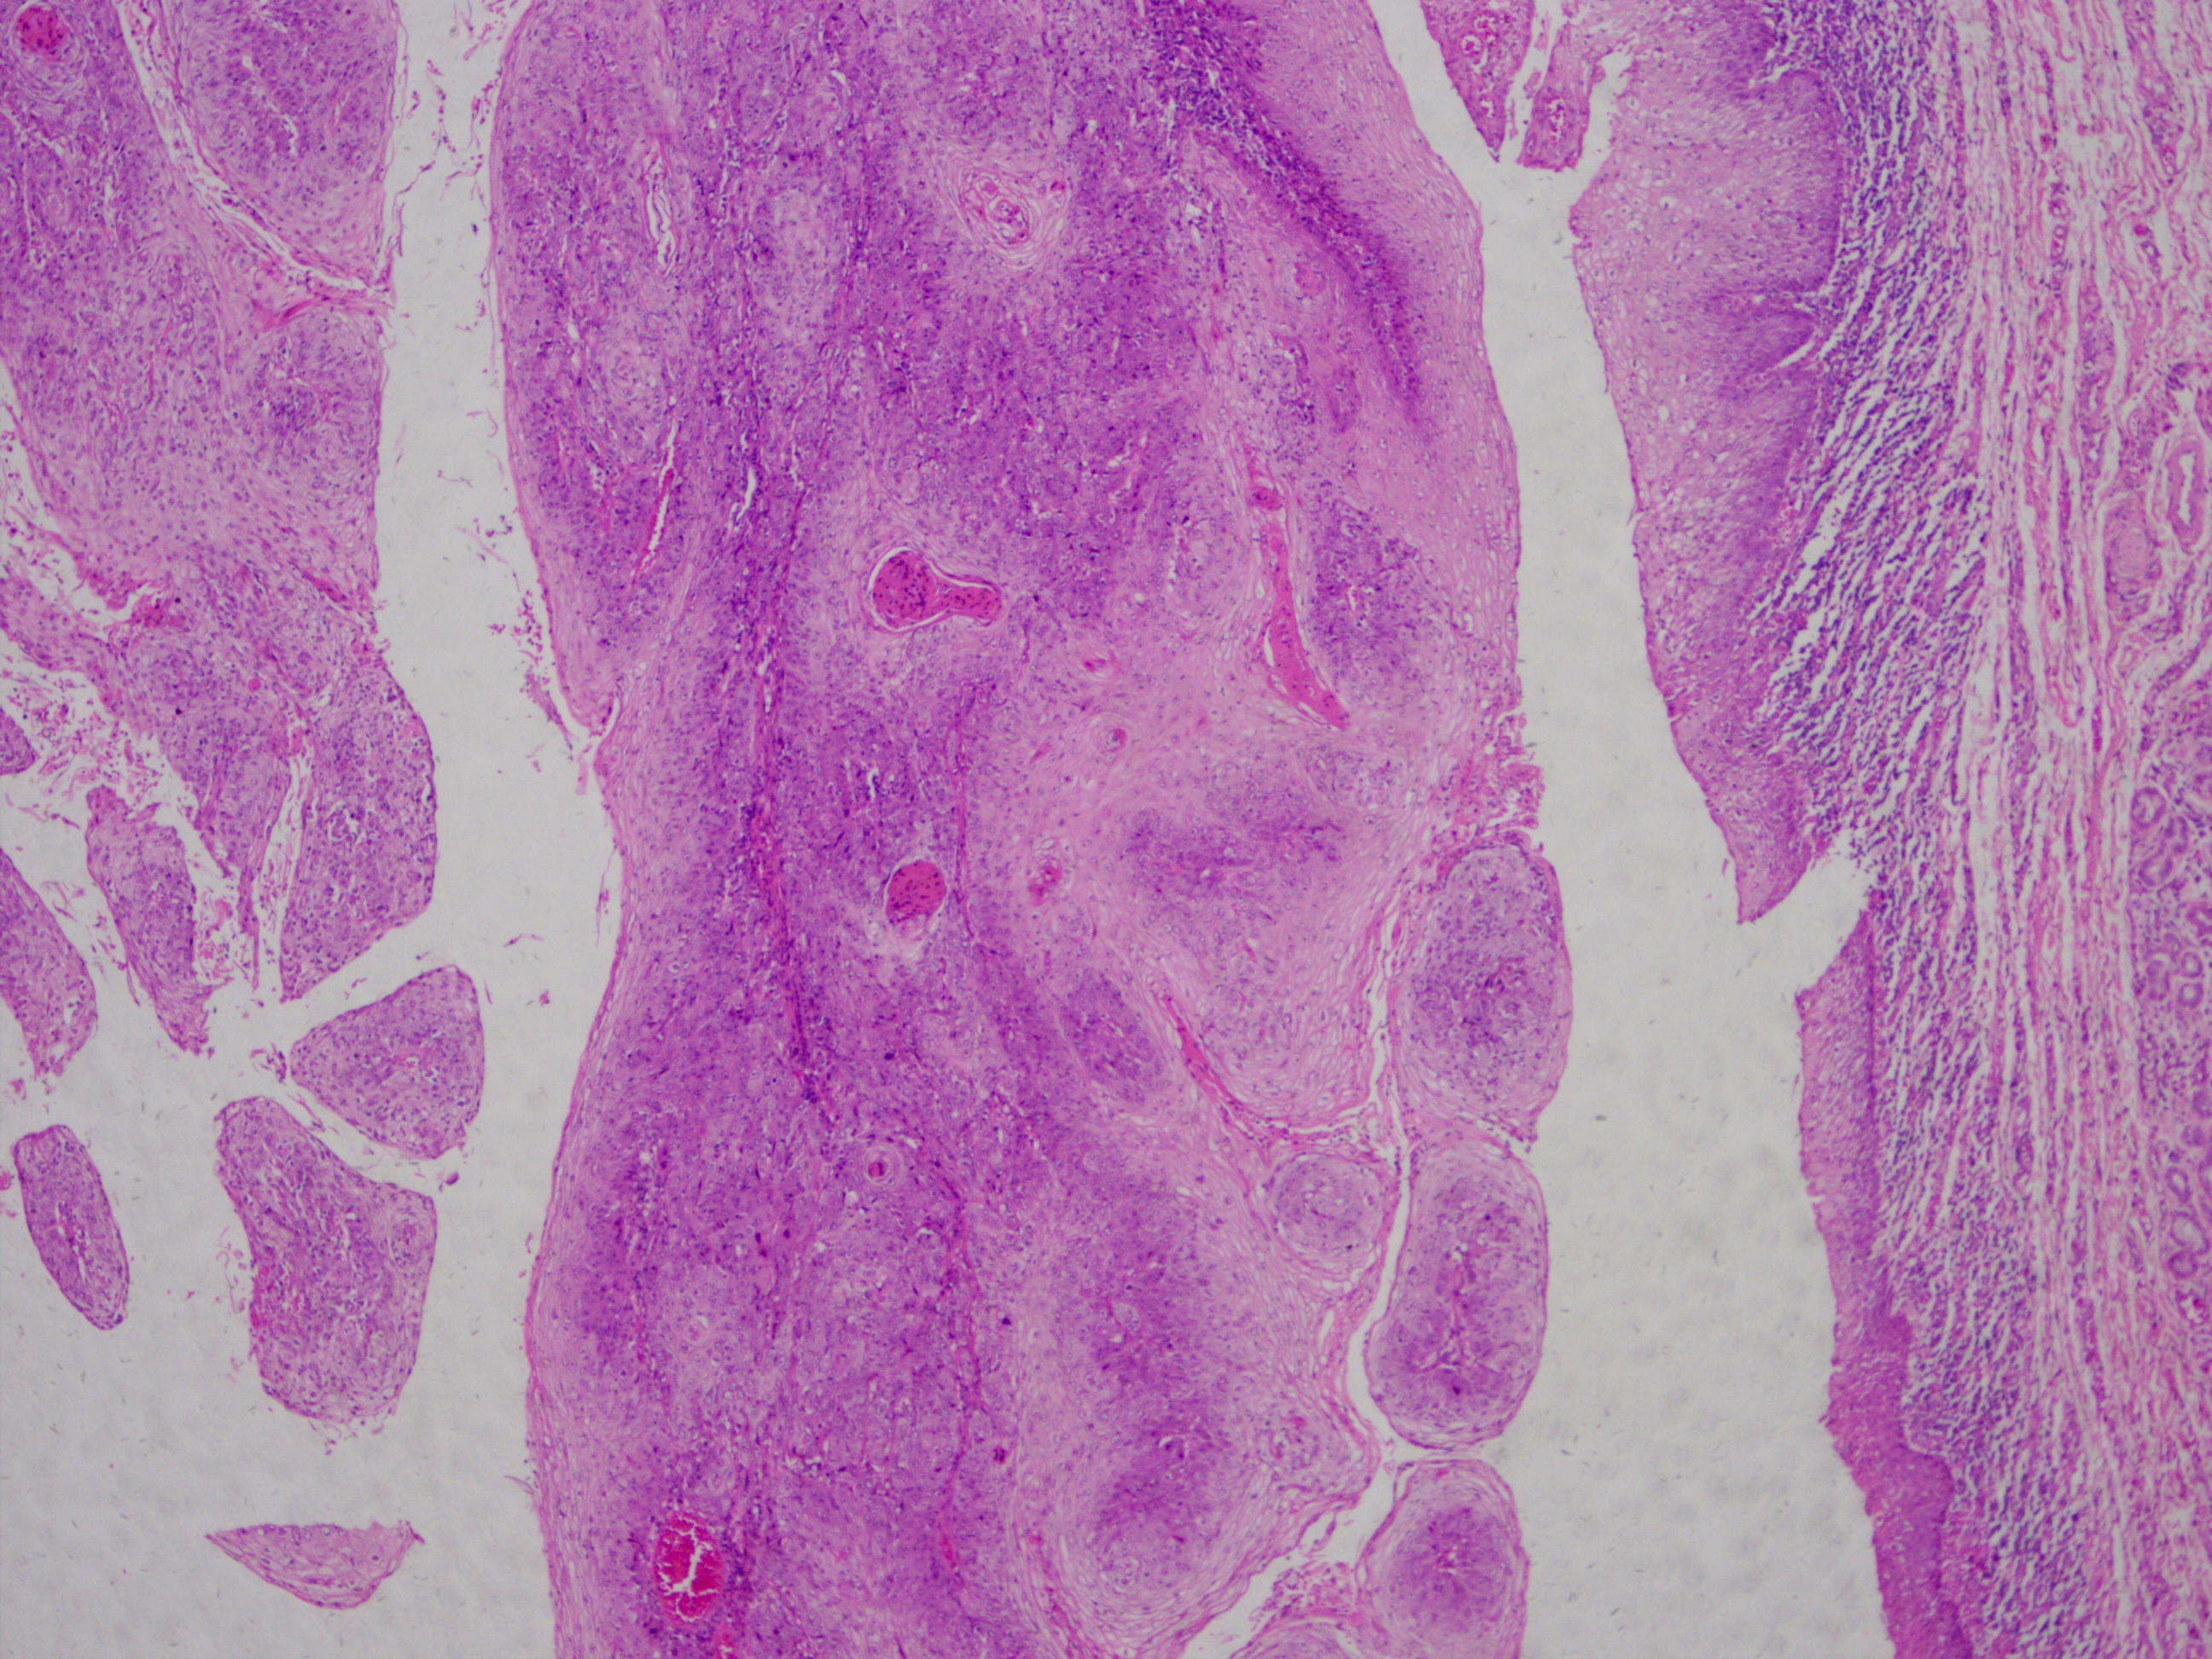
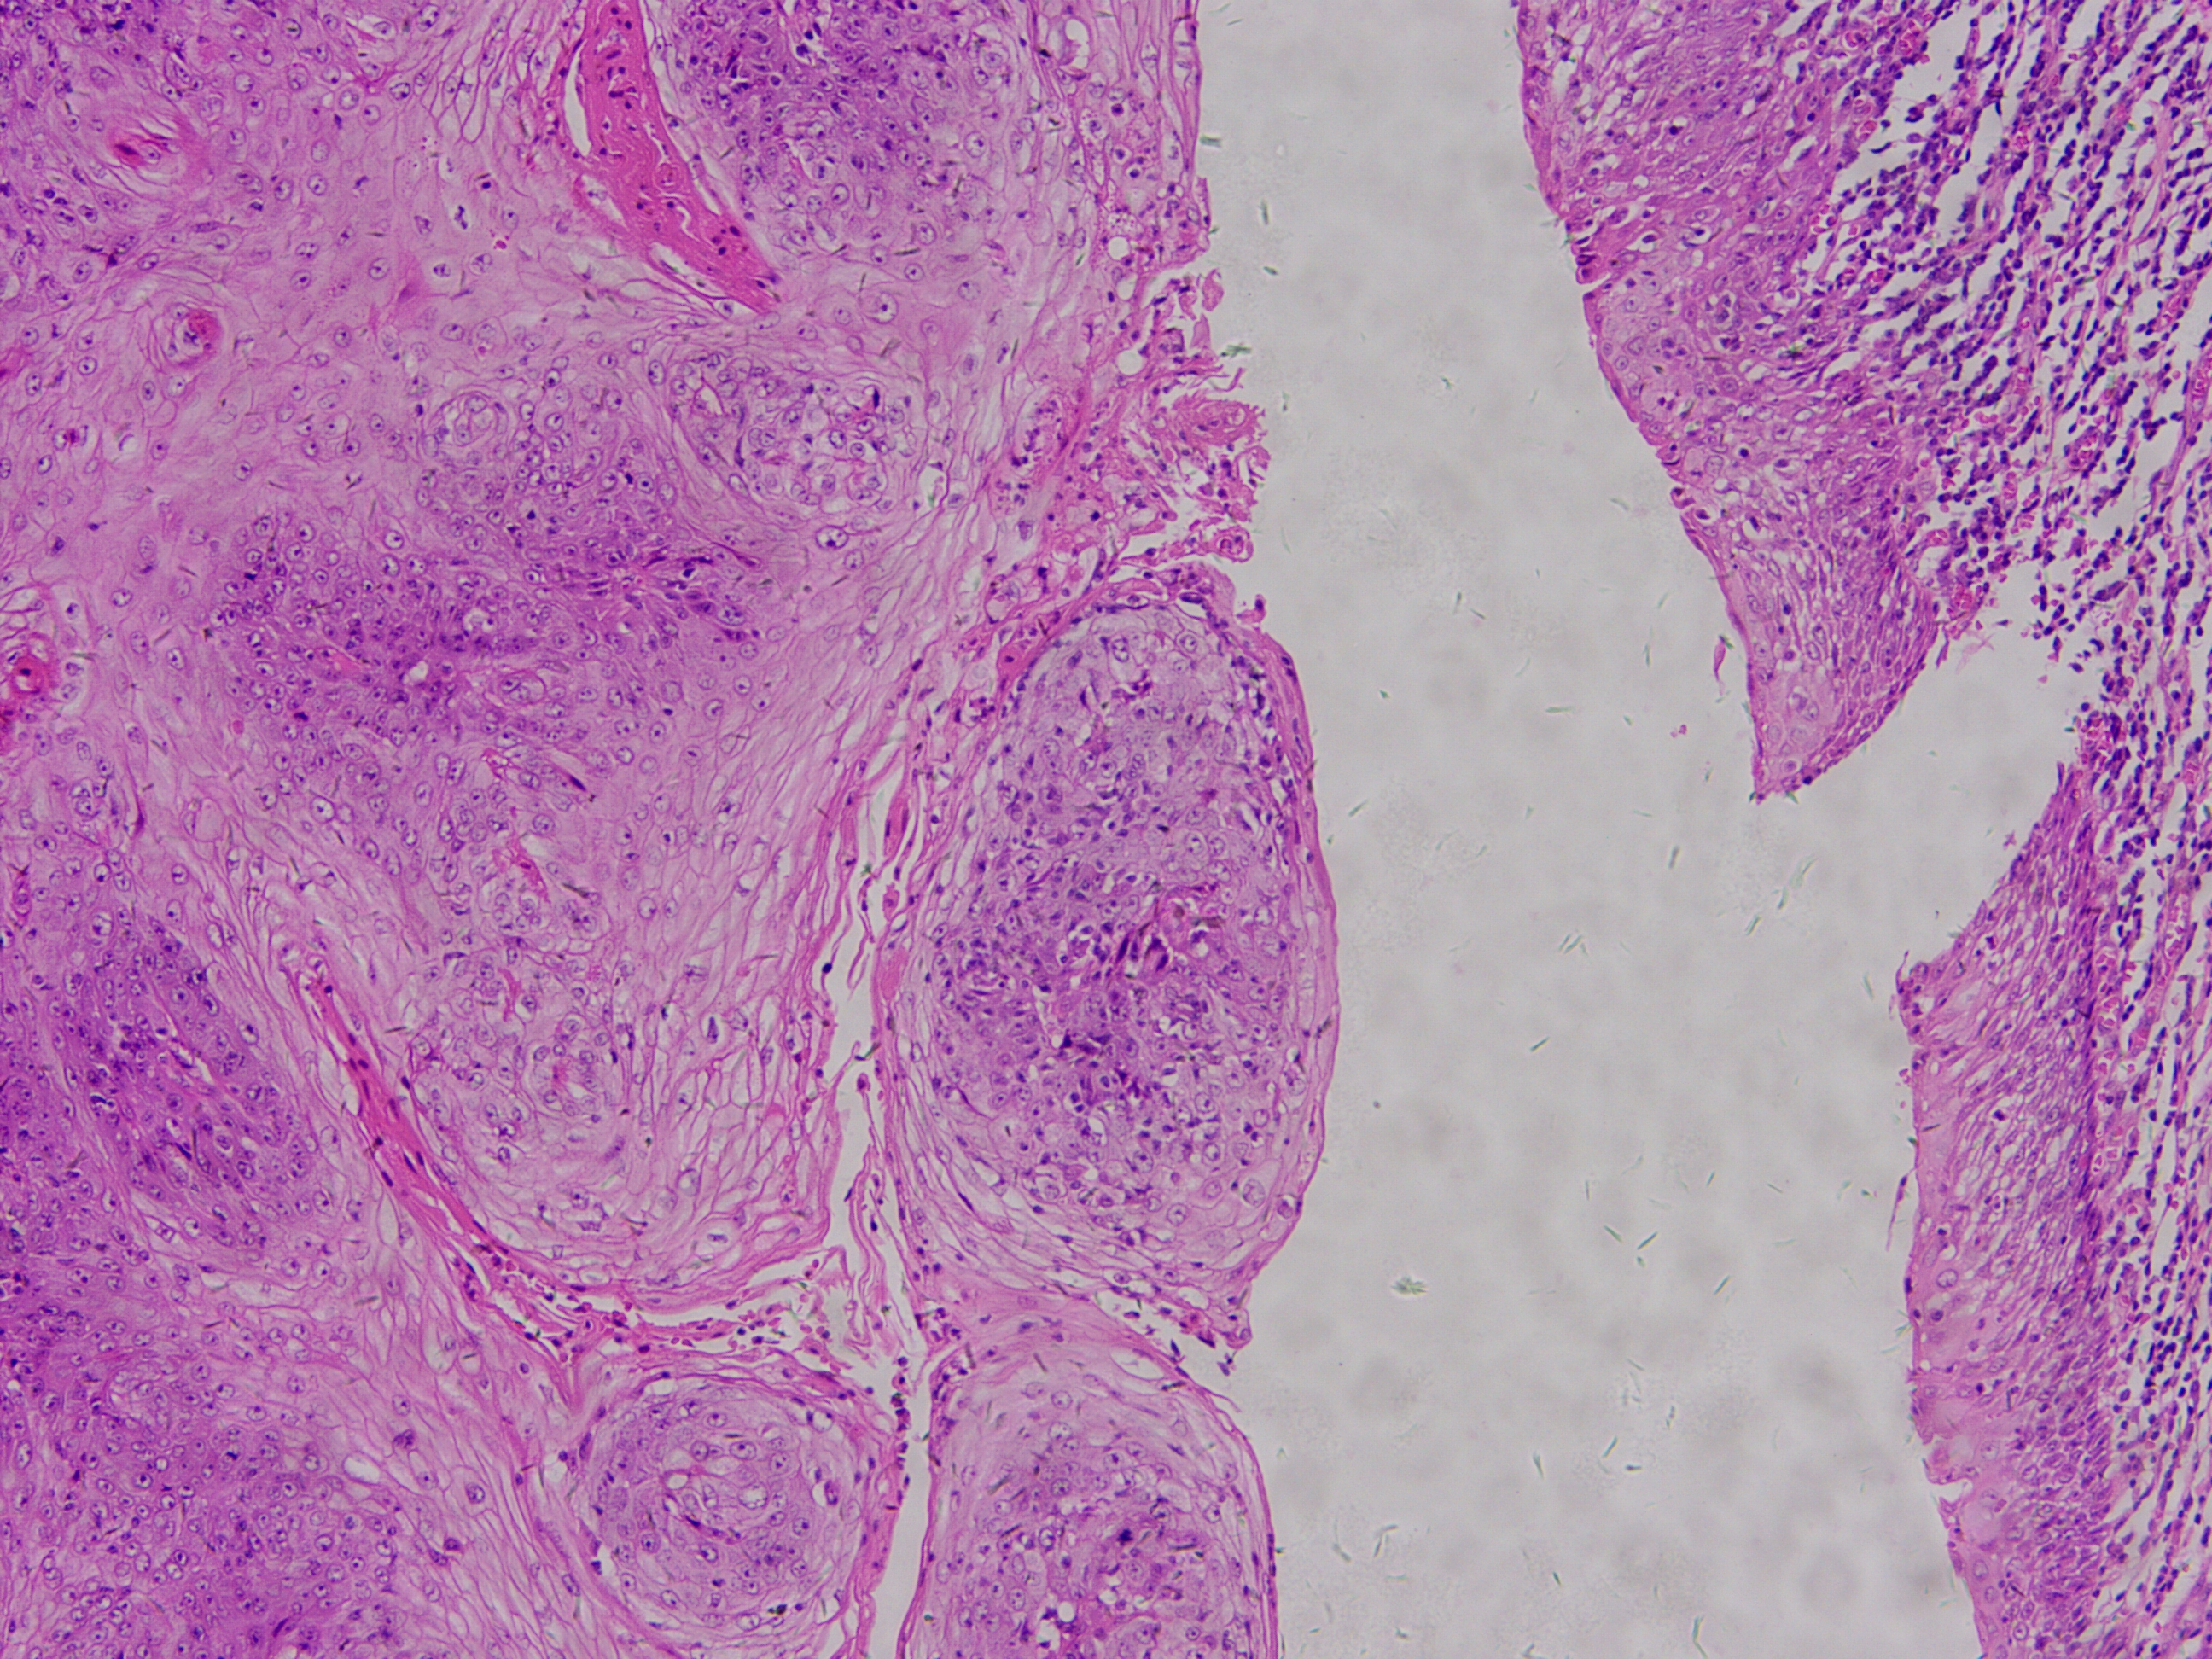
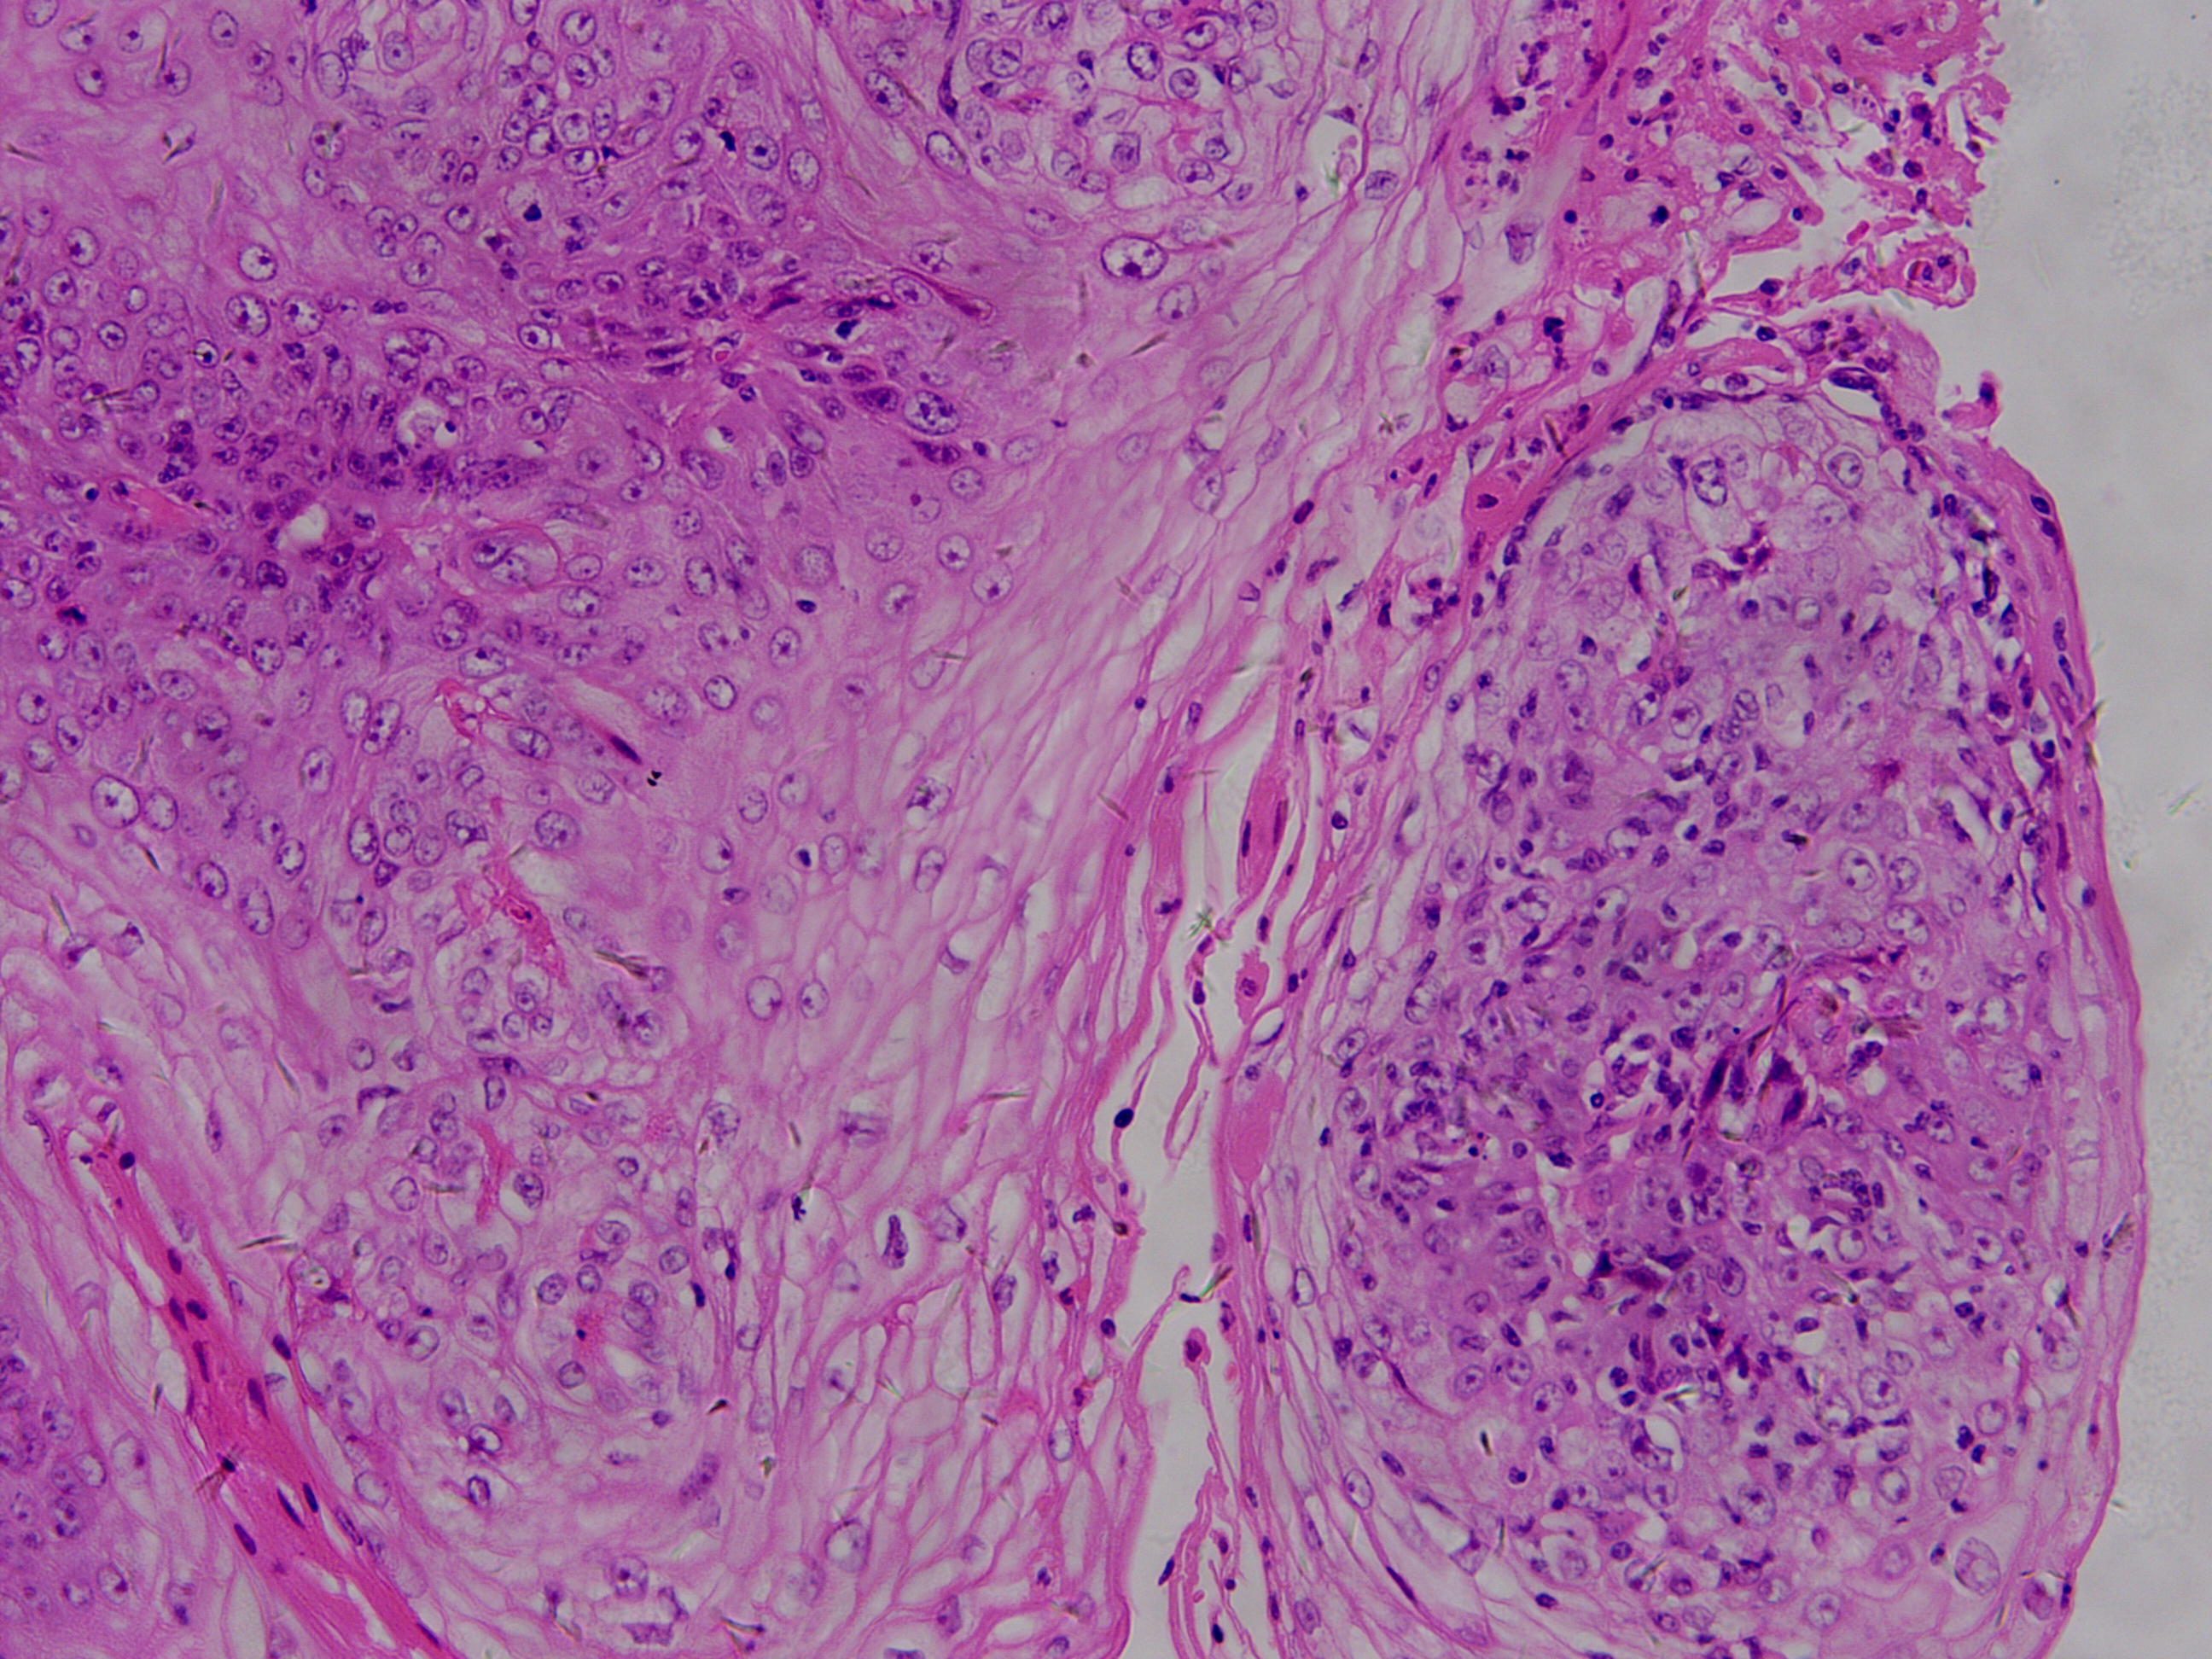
Paraffin section from the gingiva or jaw, H&E: three views of one area from the lesion at ×40, ×100 and ×200, in that order.
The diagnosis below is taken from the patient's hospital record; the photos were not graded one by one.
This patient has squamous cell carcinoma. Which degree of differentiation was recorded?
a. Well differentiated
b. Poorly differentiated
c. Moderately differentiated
Answer: a. Well differentiated.